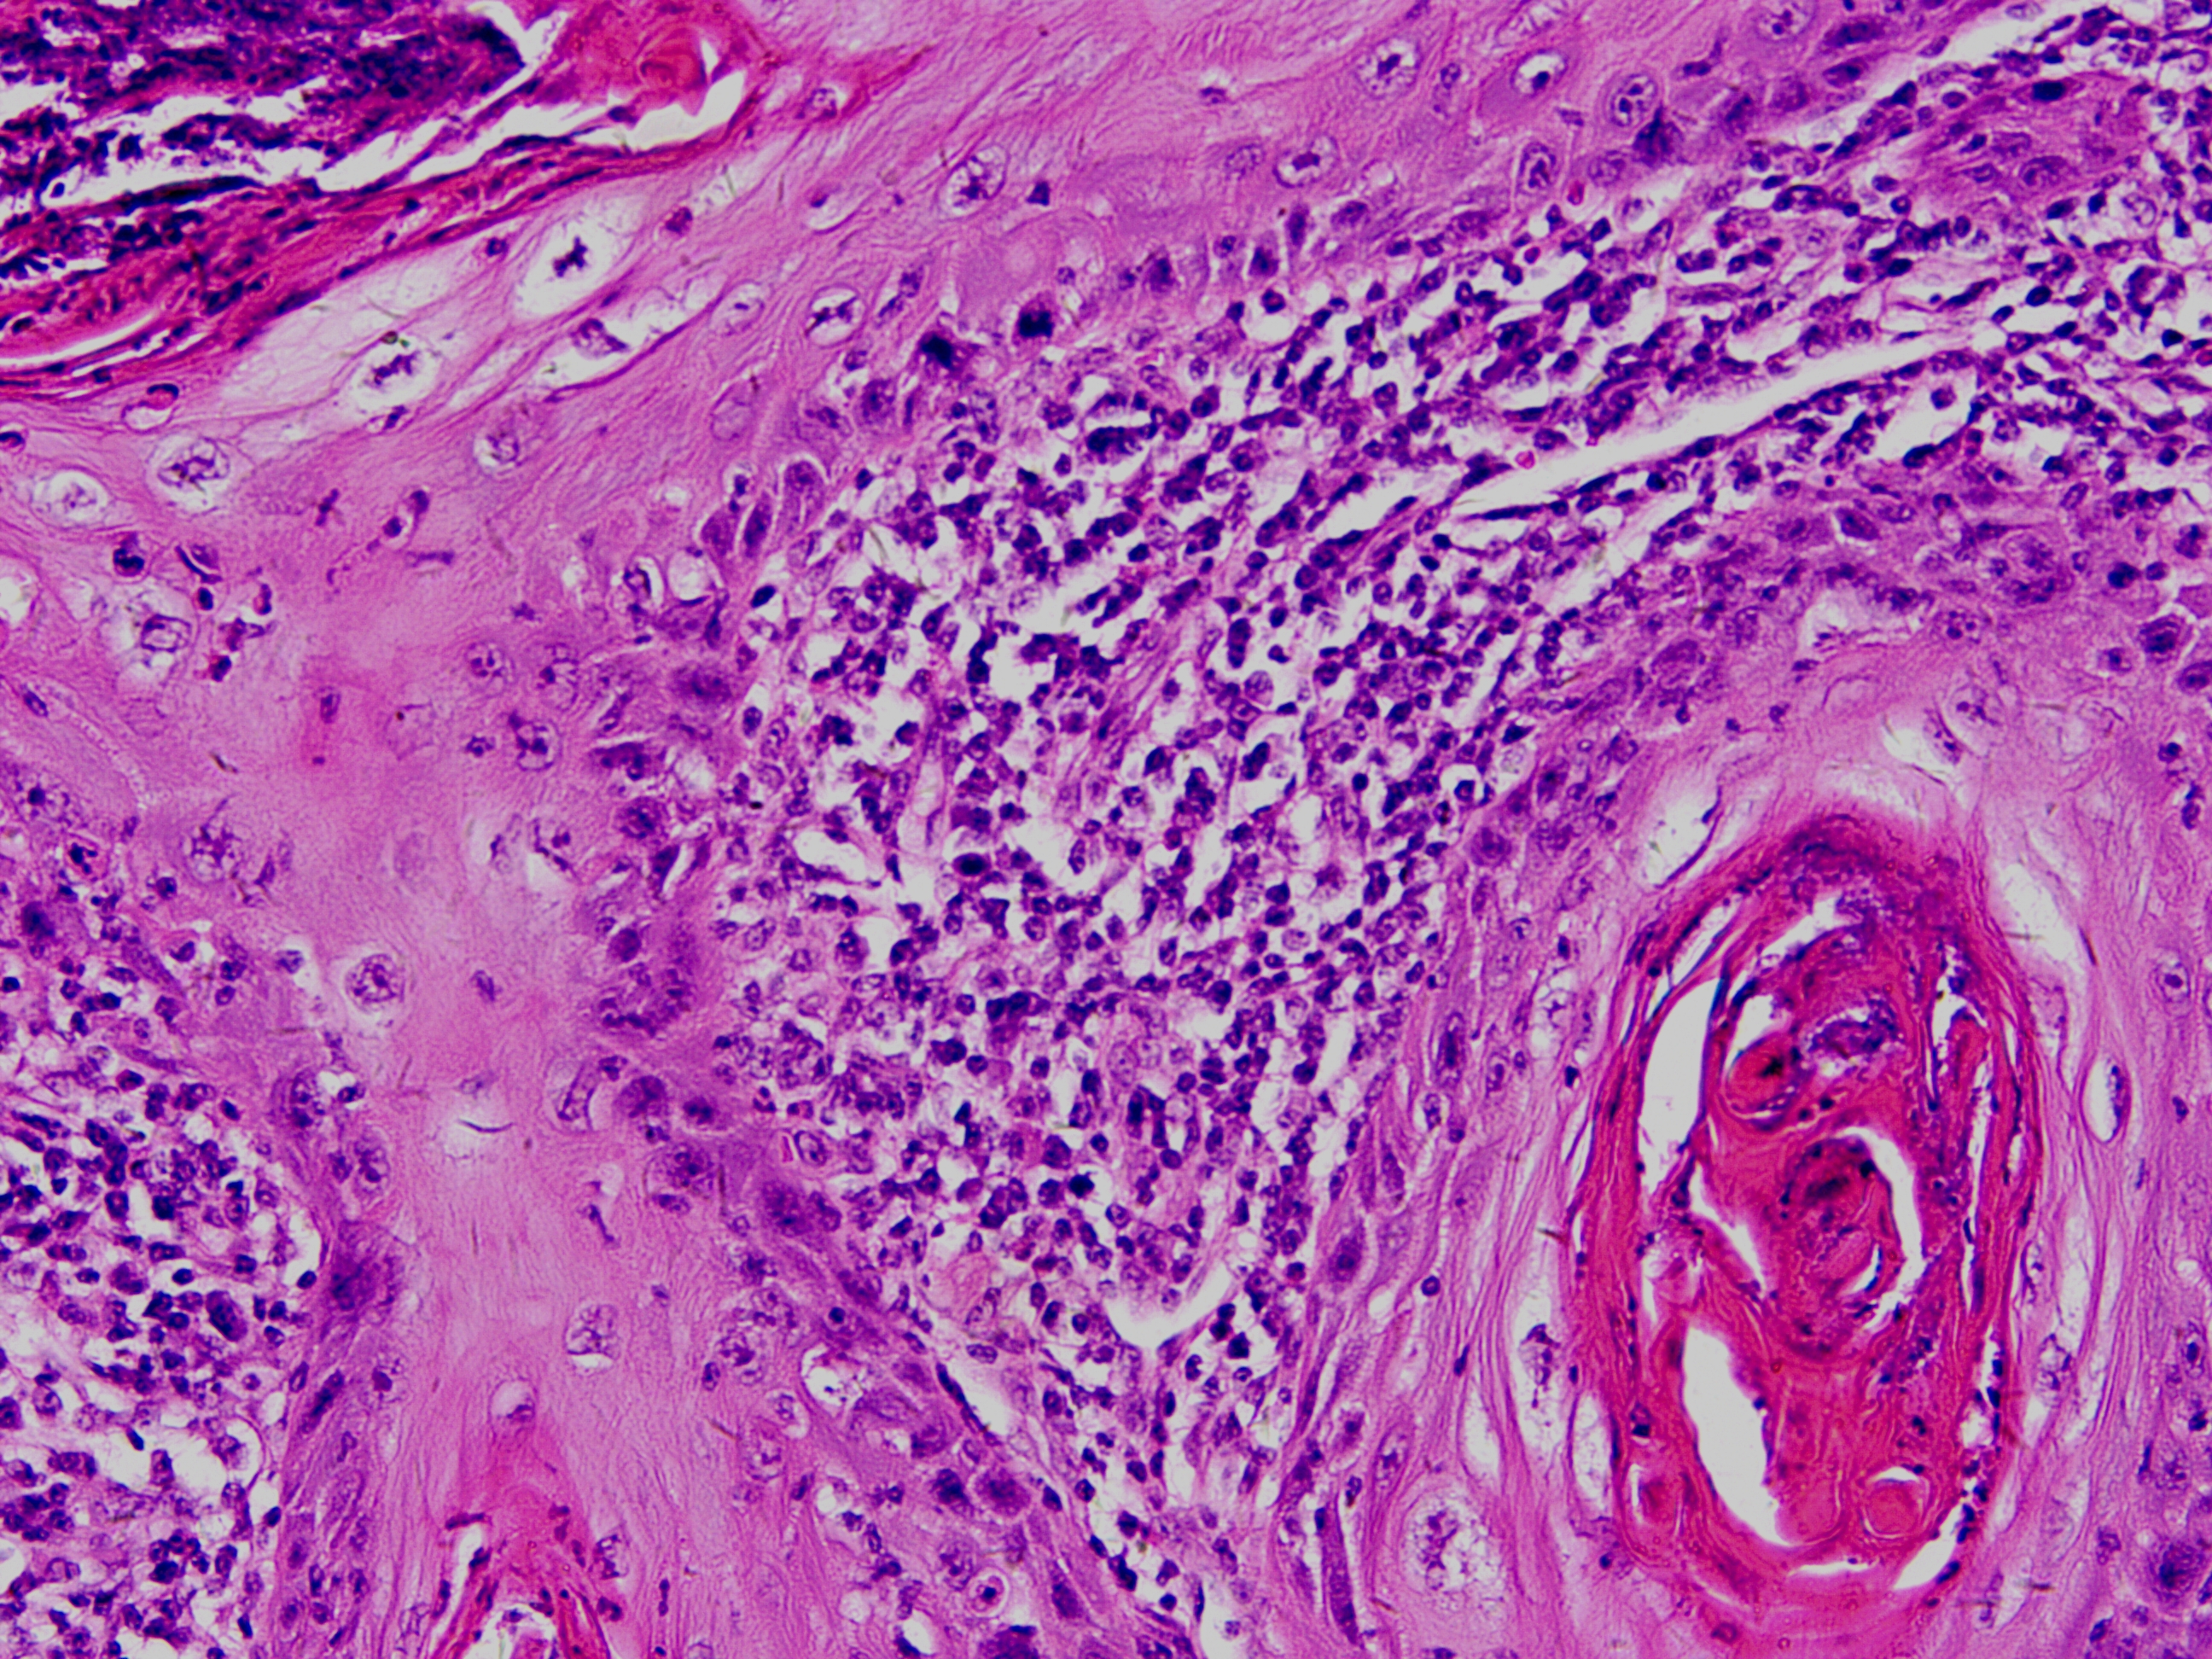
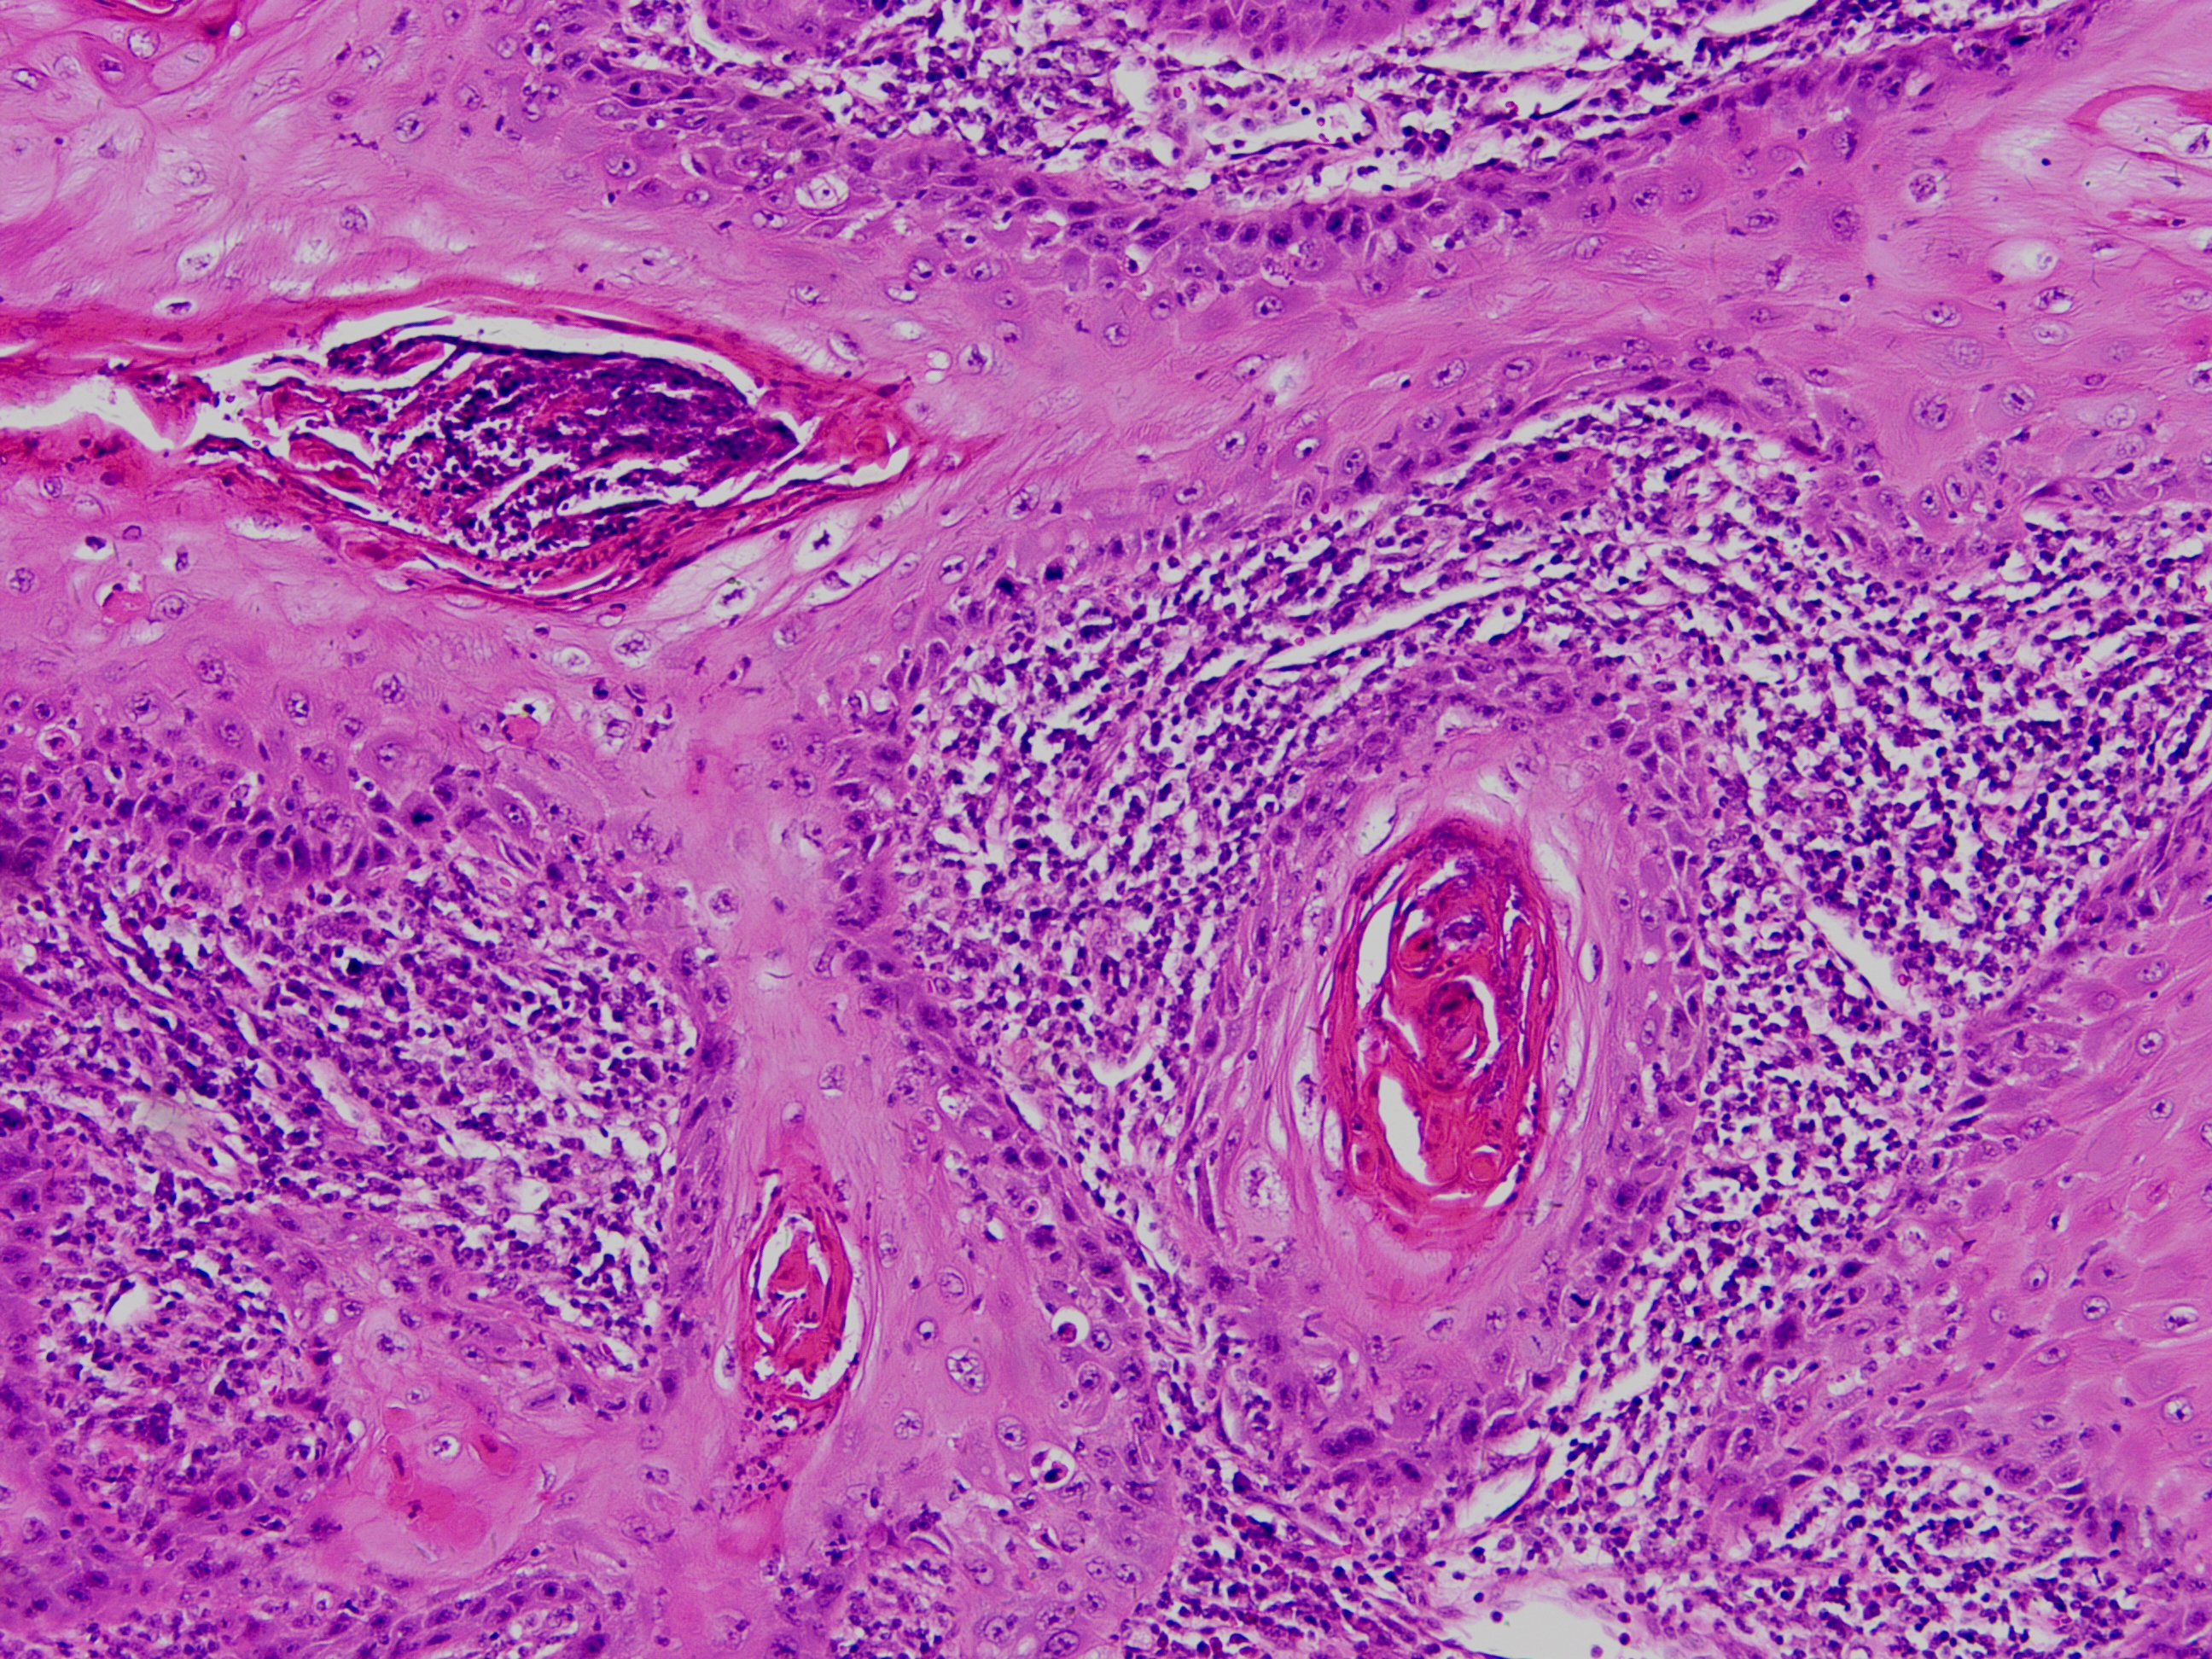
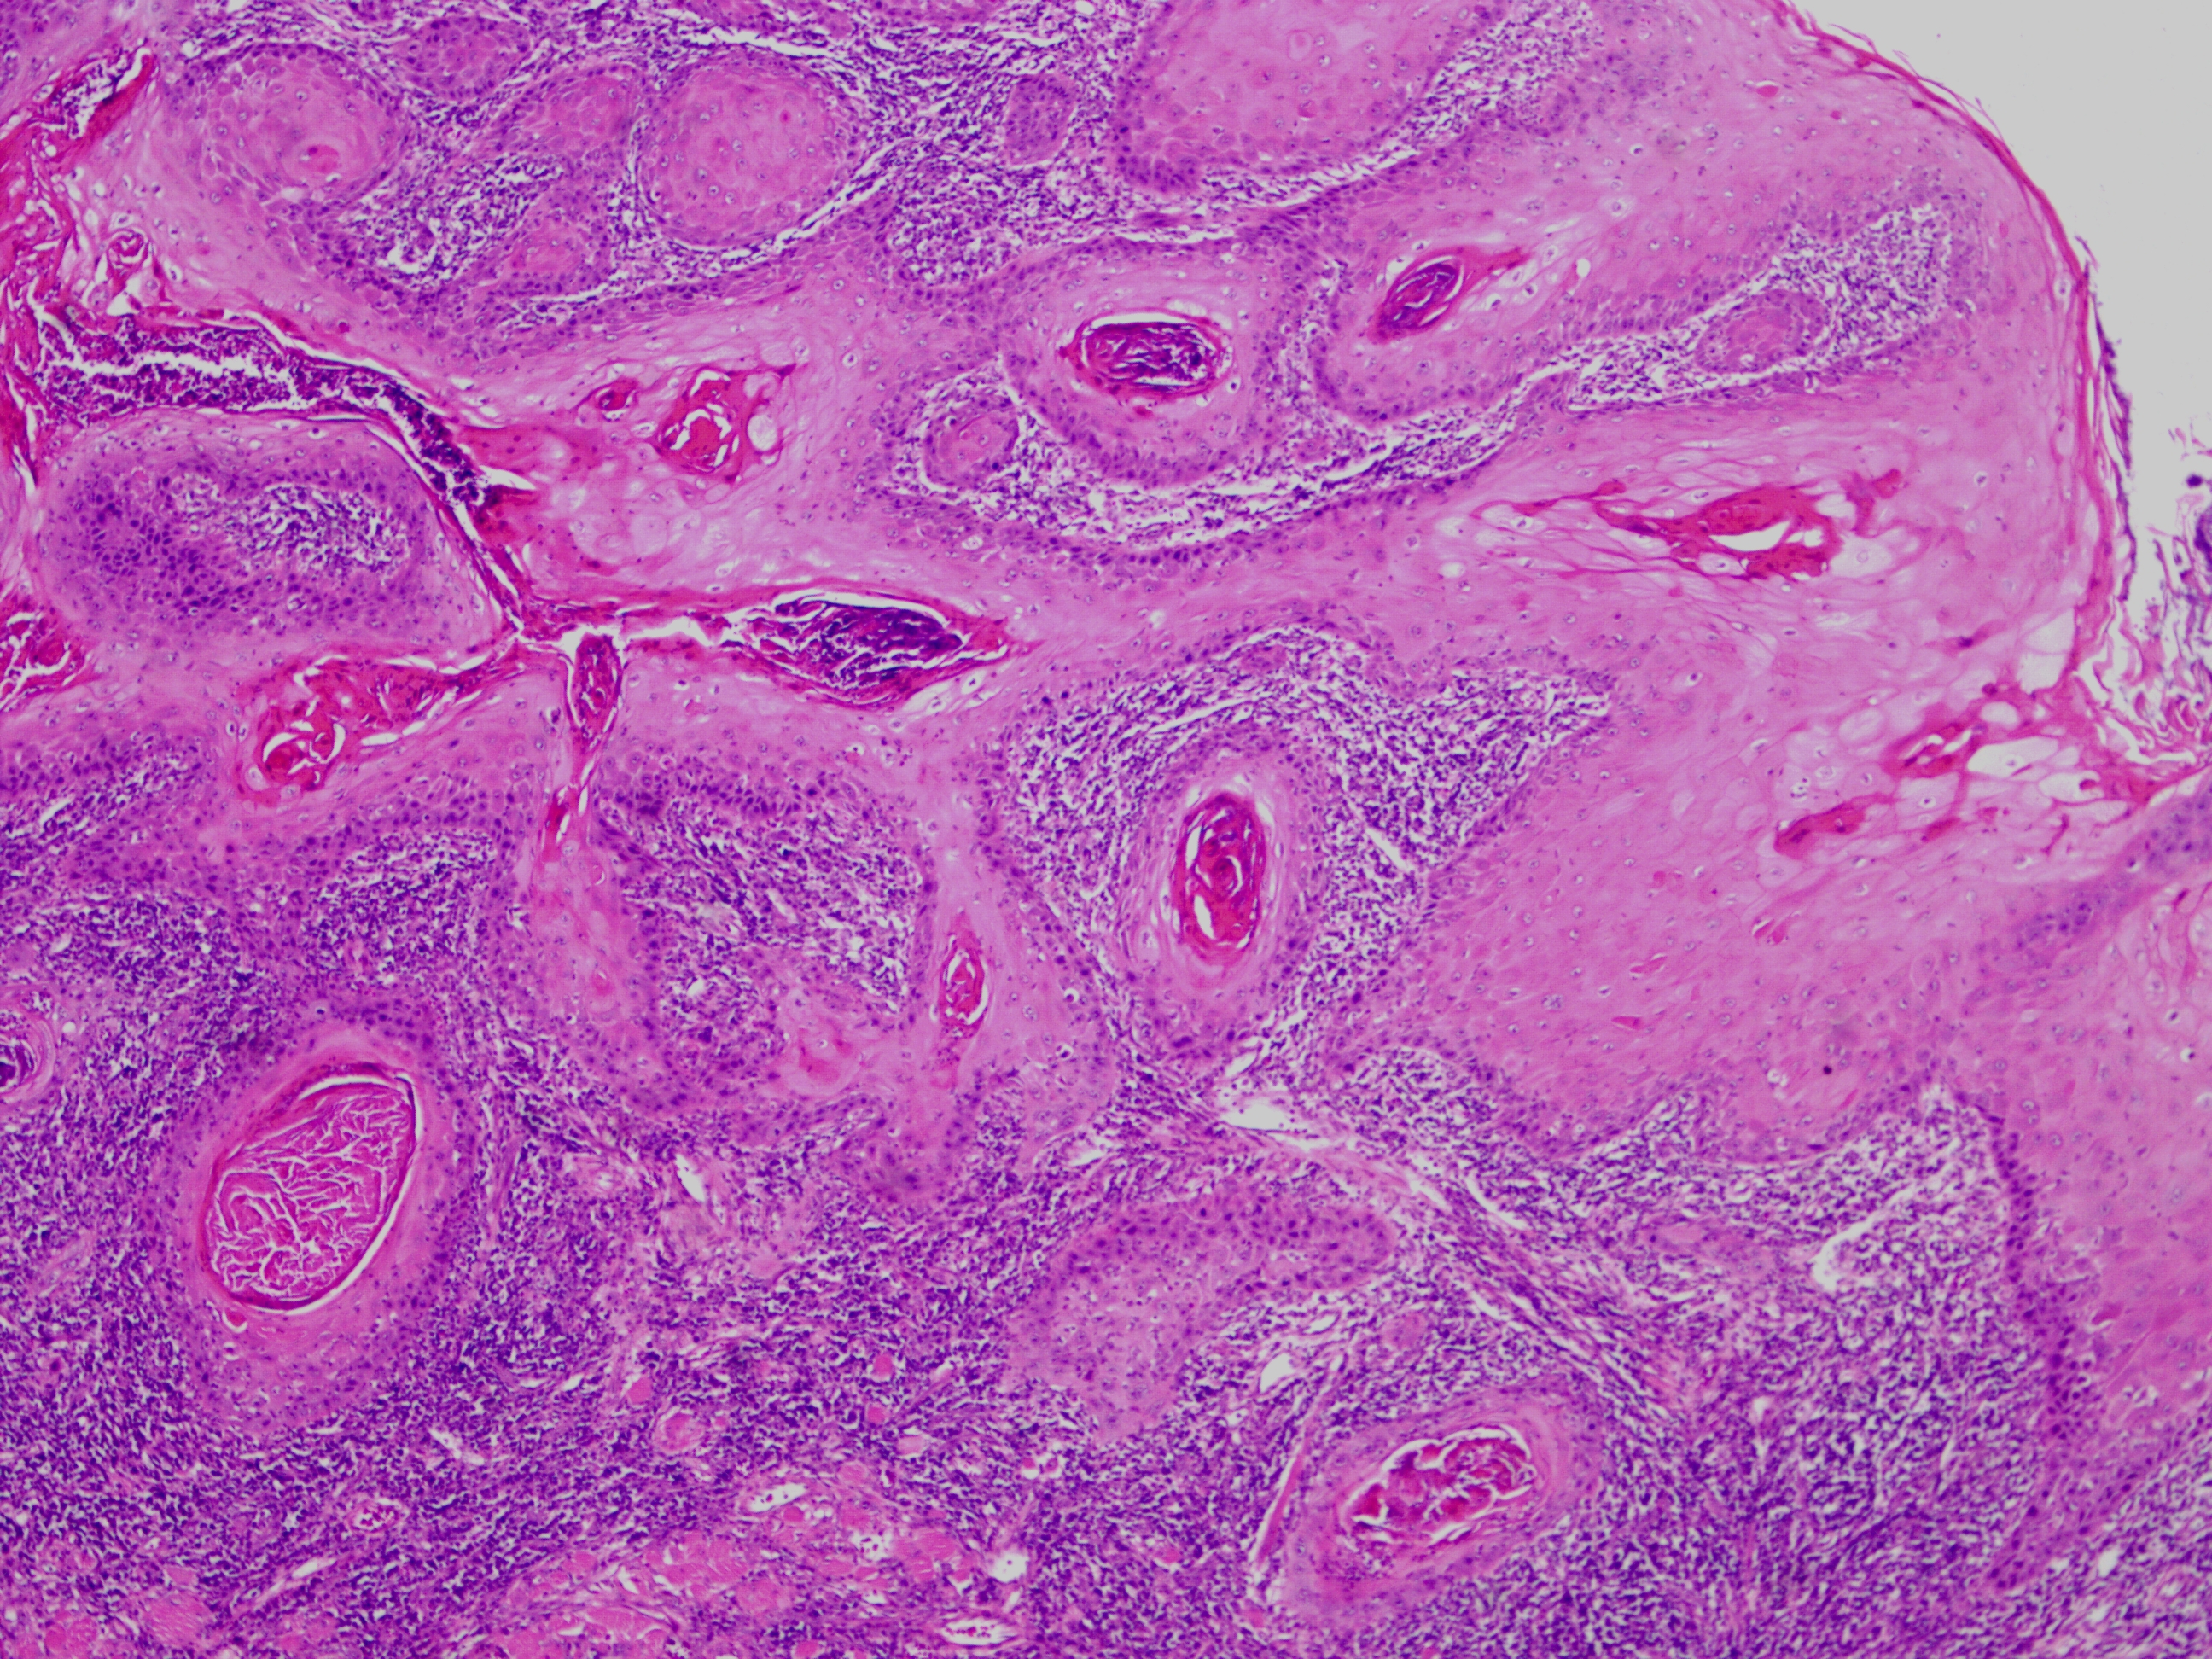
Histology of a lesion of the tongue (H&E). The pathologist photographed the tumor core using 20x, 10x and 4x objectives, in that order.
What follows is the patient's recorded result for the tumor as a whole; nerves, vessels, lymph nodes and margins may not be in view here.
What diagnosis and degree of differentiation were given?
Squamous cell carcinoma (SCC), well differentiated.
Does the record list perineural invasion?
No, none was recorded.
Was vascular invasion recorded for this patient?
No, none was recorded.
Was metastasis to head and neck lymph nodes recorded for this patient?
No.
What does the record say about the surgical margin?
Clear of tumor.